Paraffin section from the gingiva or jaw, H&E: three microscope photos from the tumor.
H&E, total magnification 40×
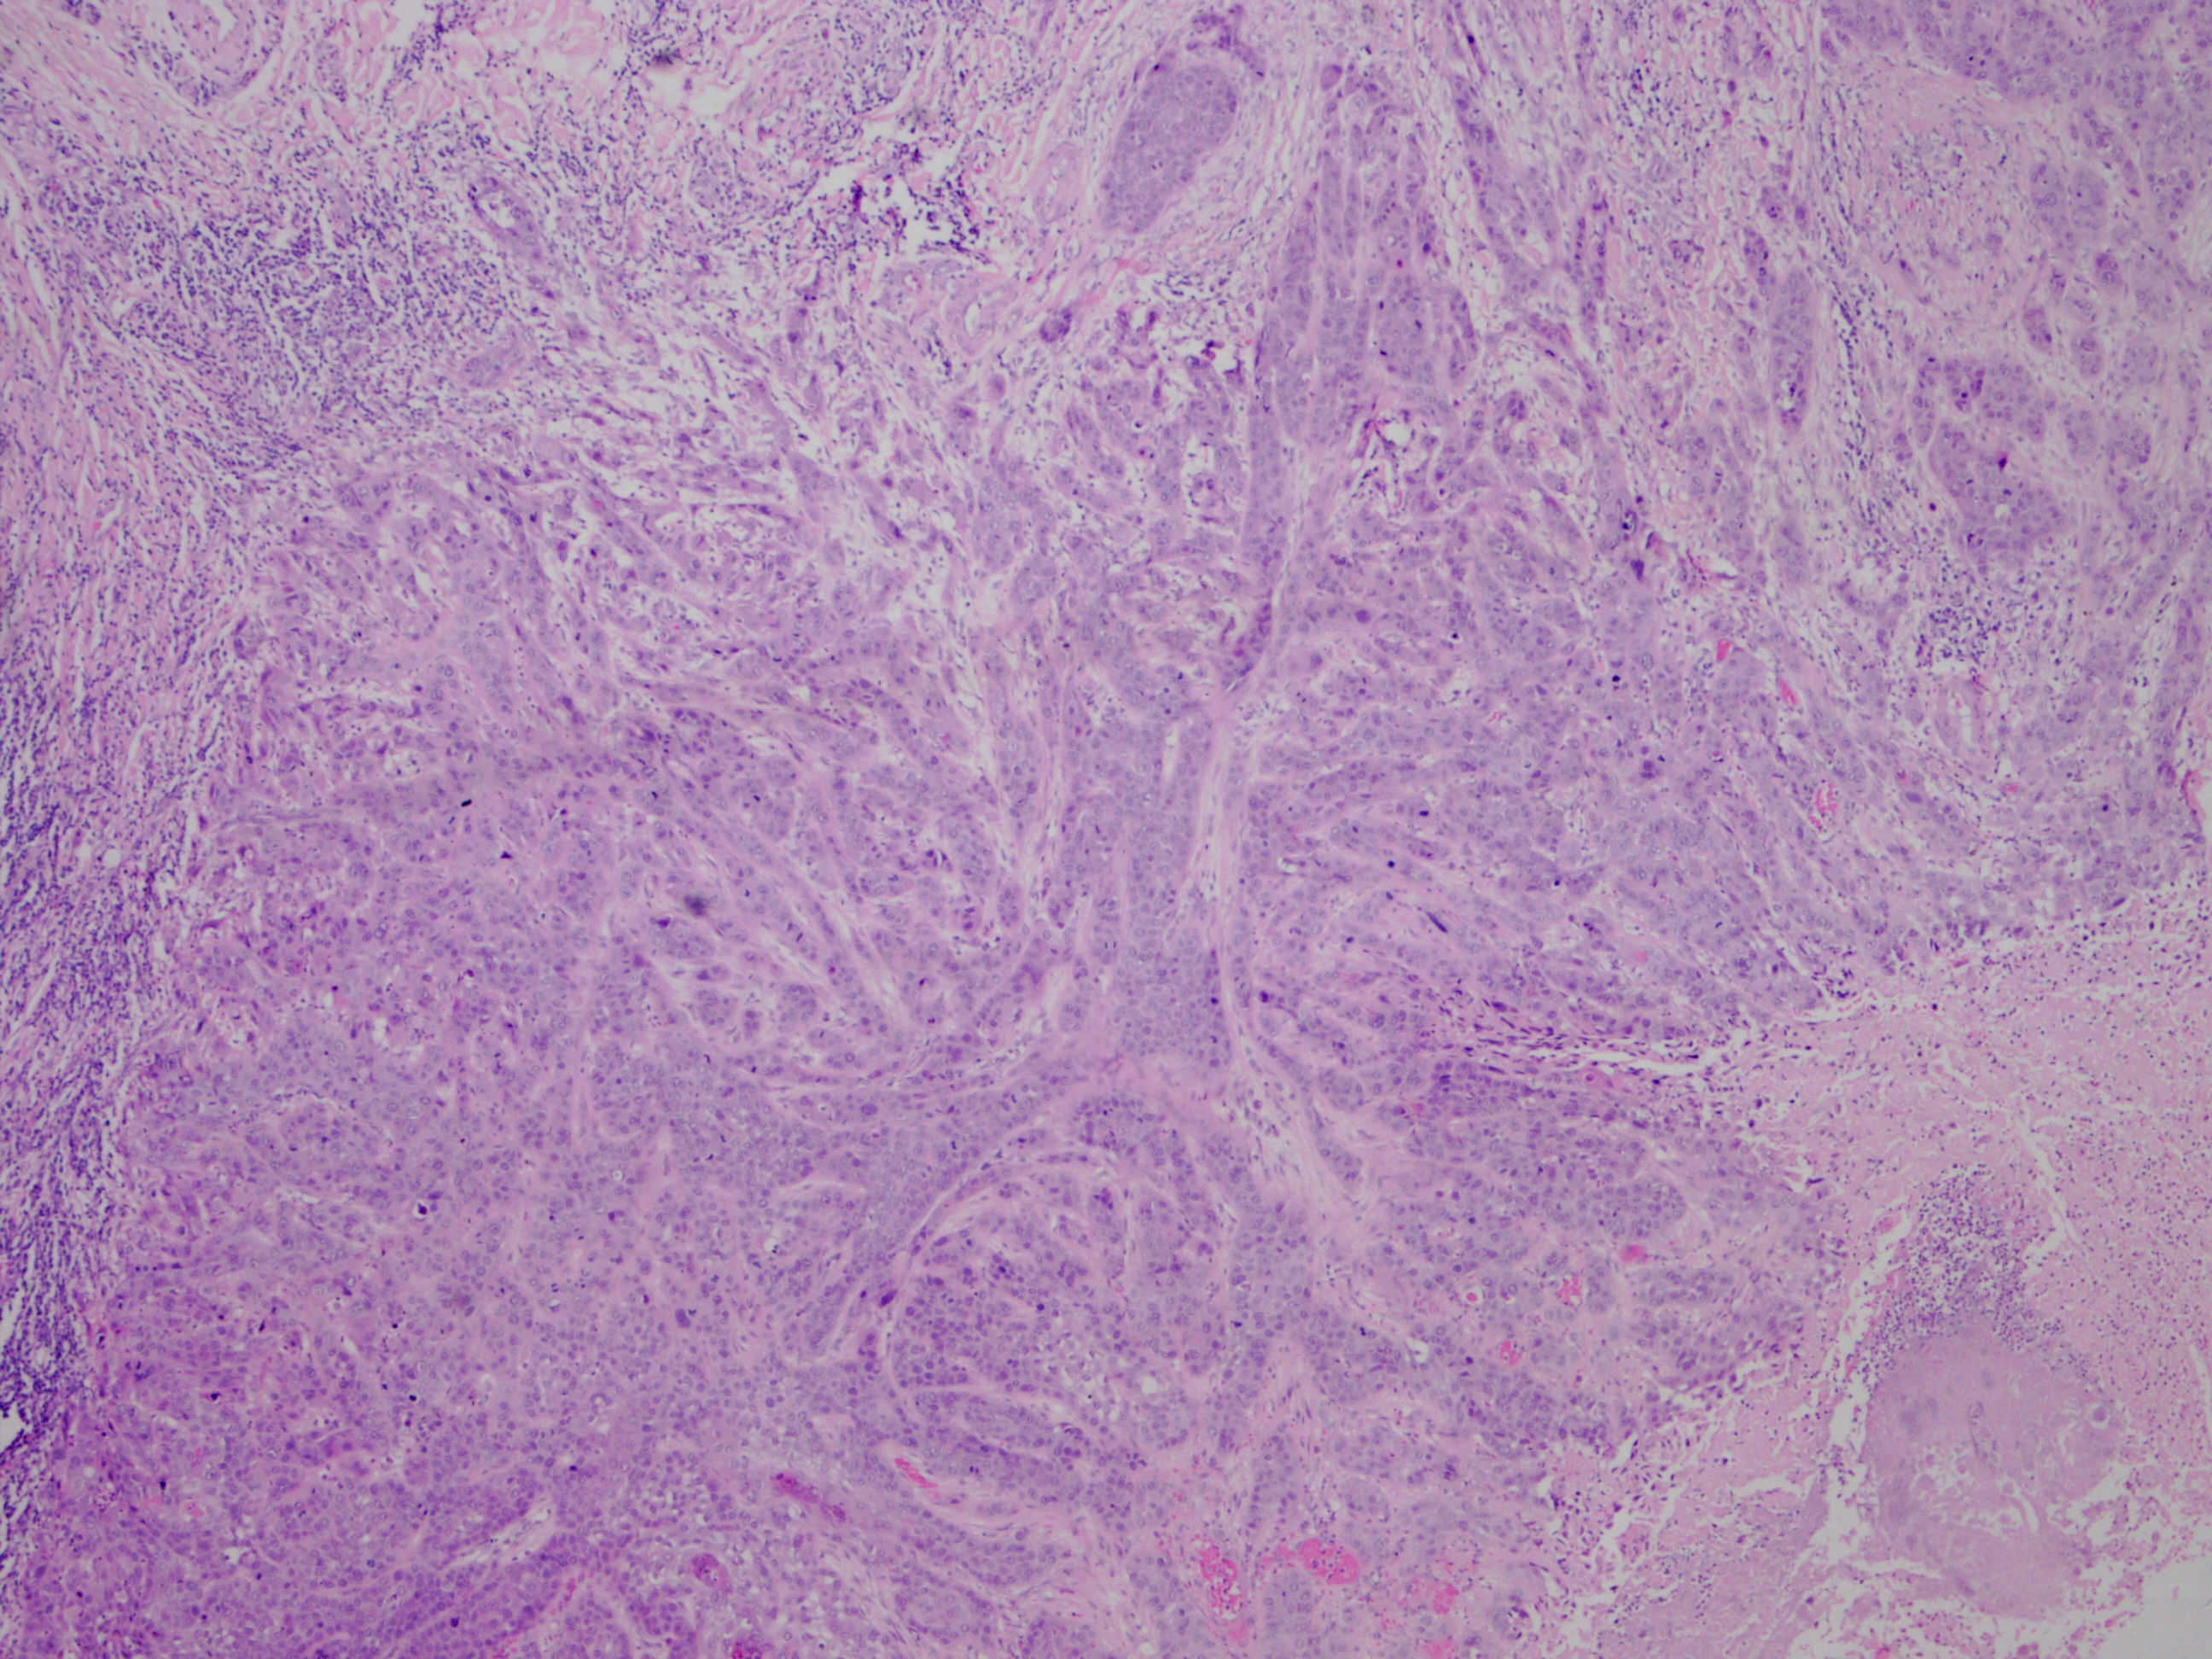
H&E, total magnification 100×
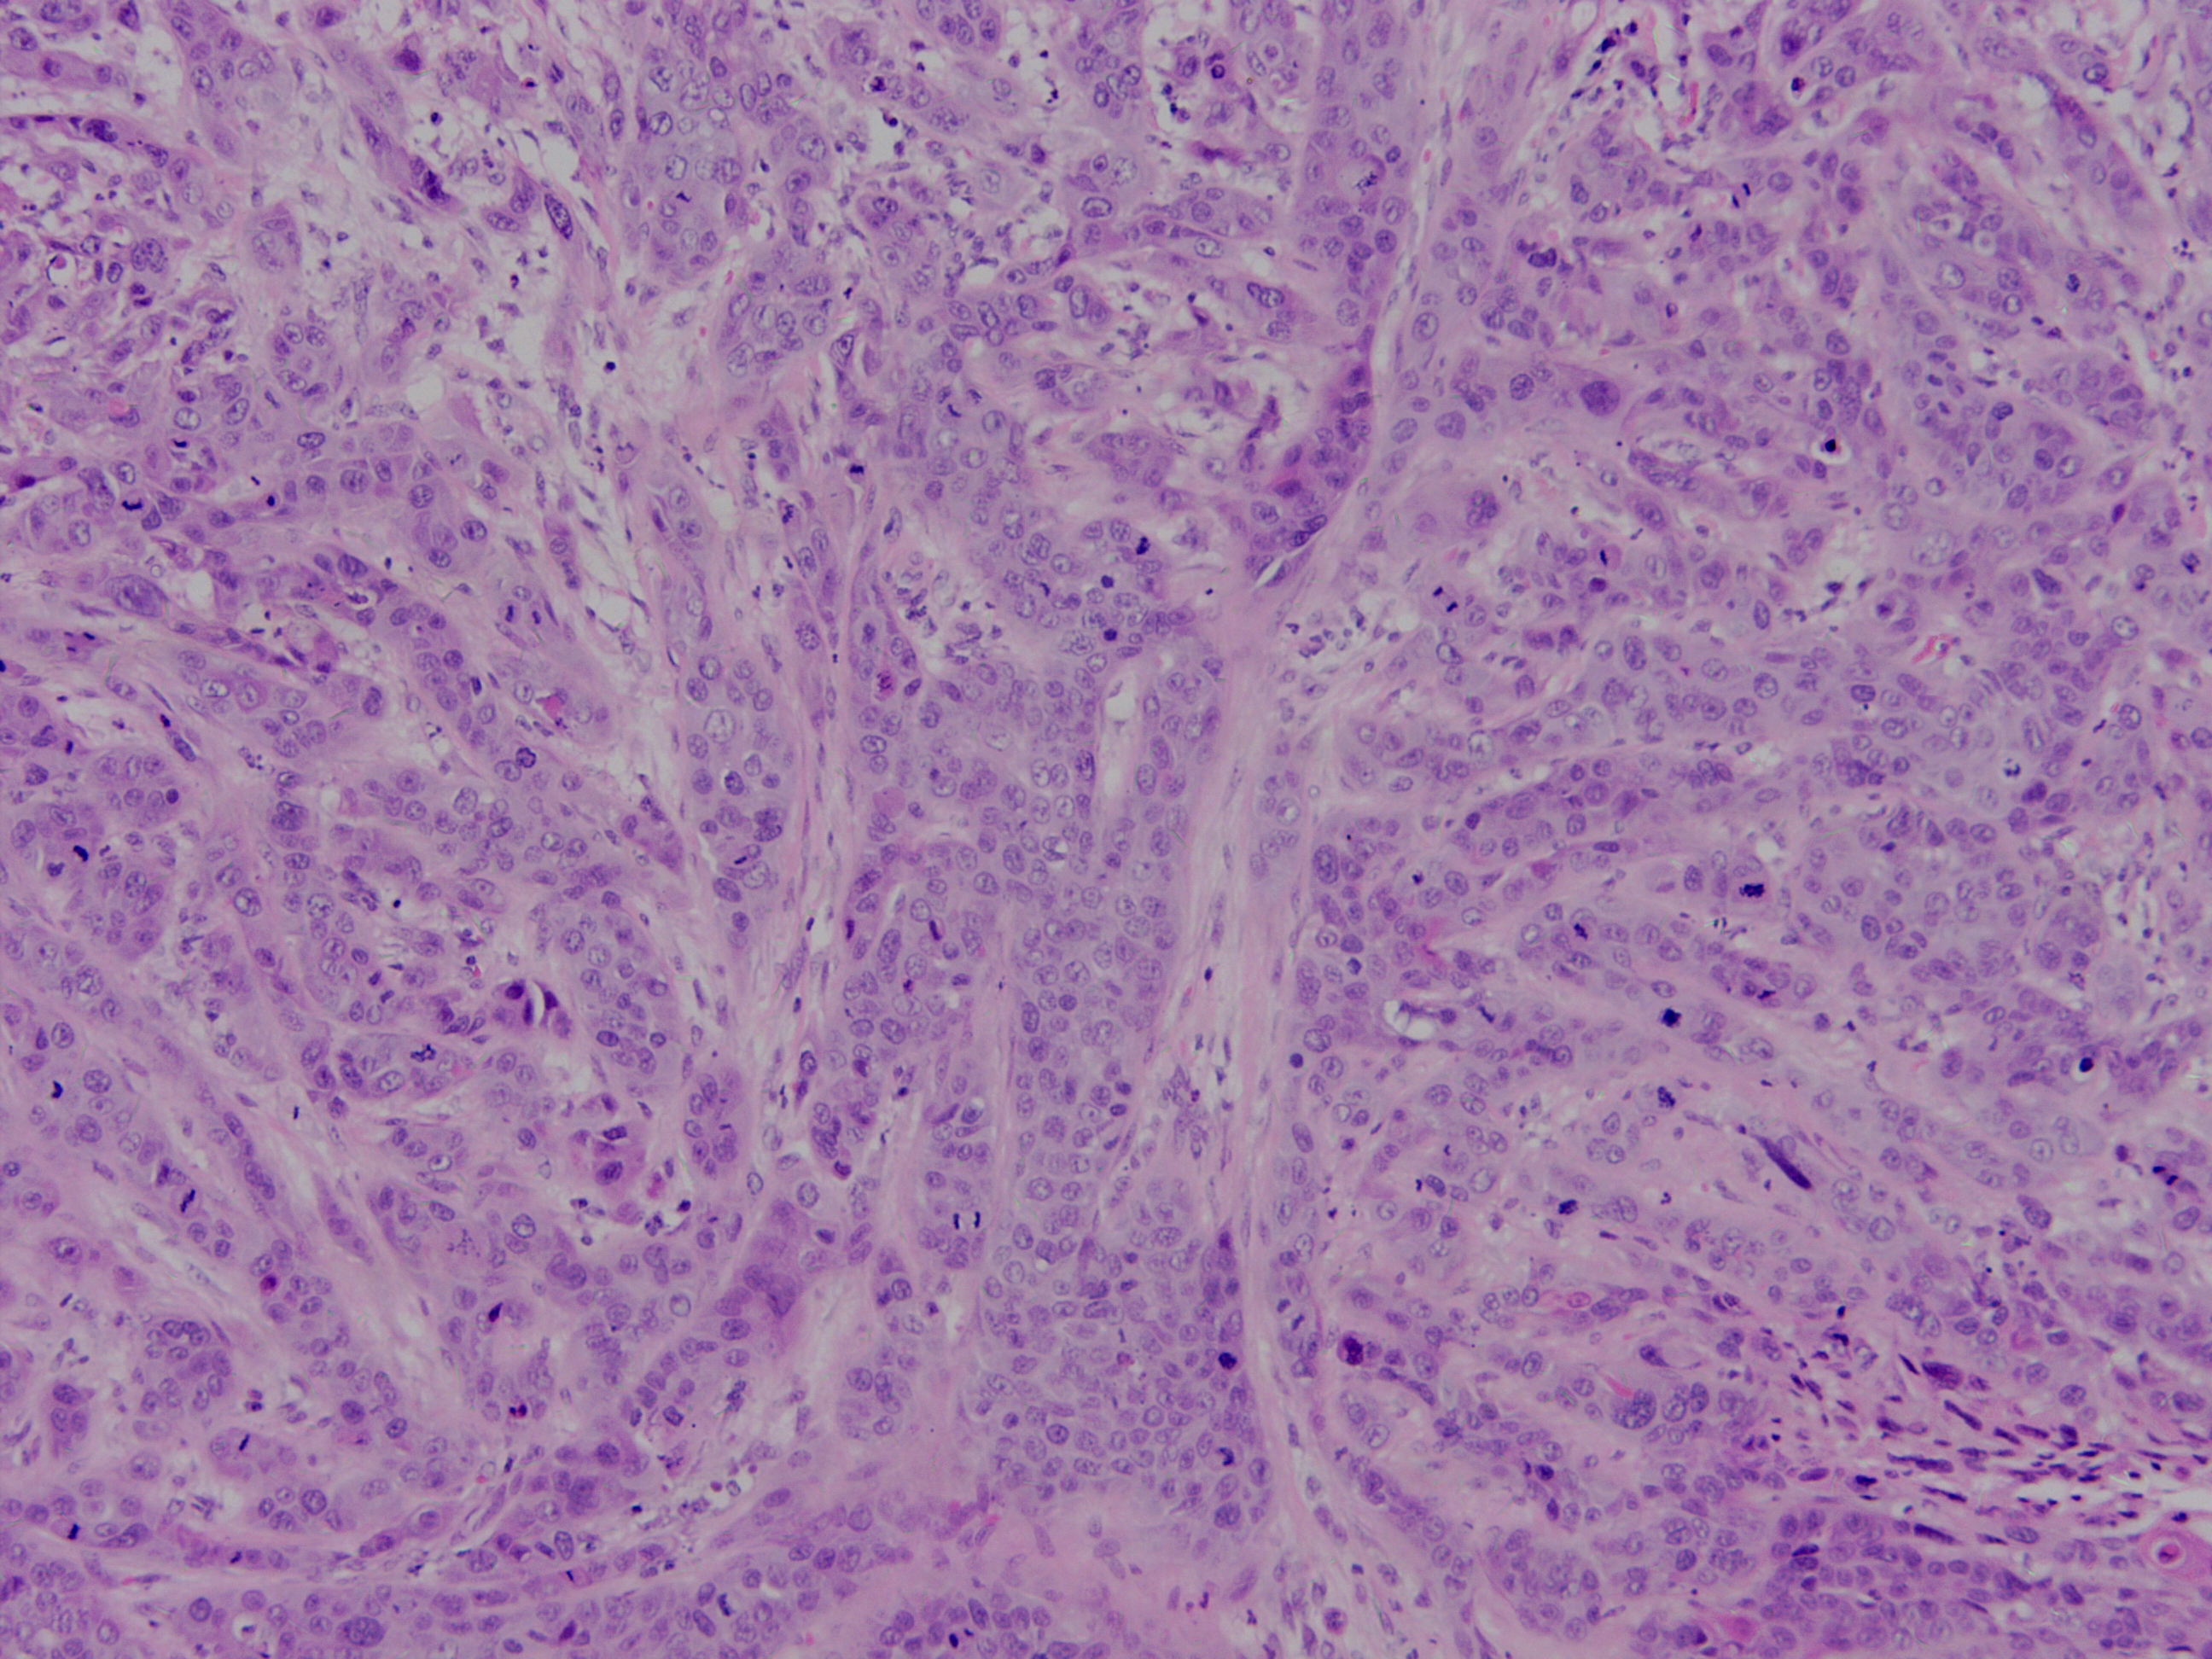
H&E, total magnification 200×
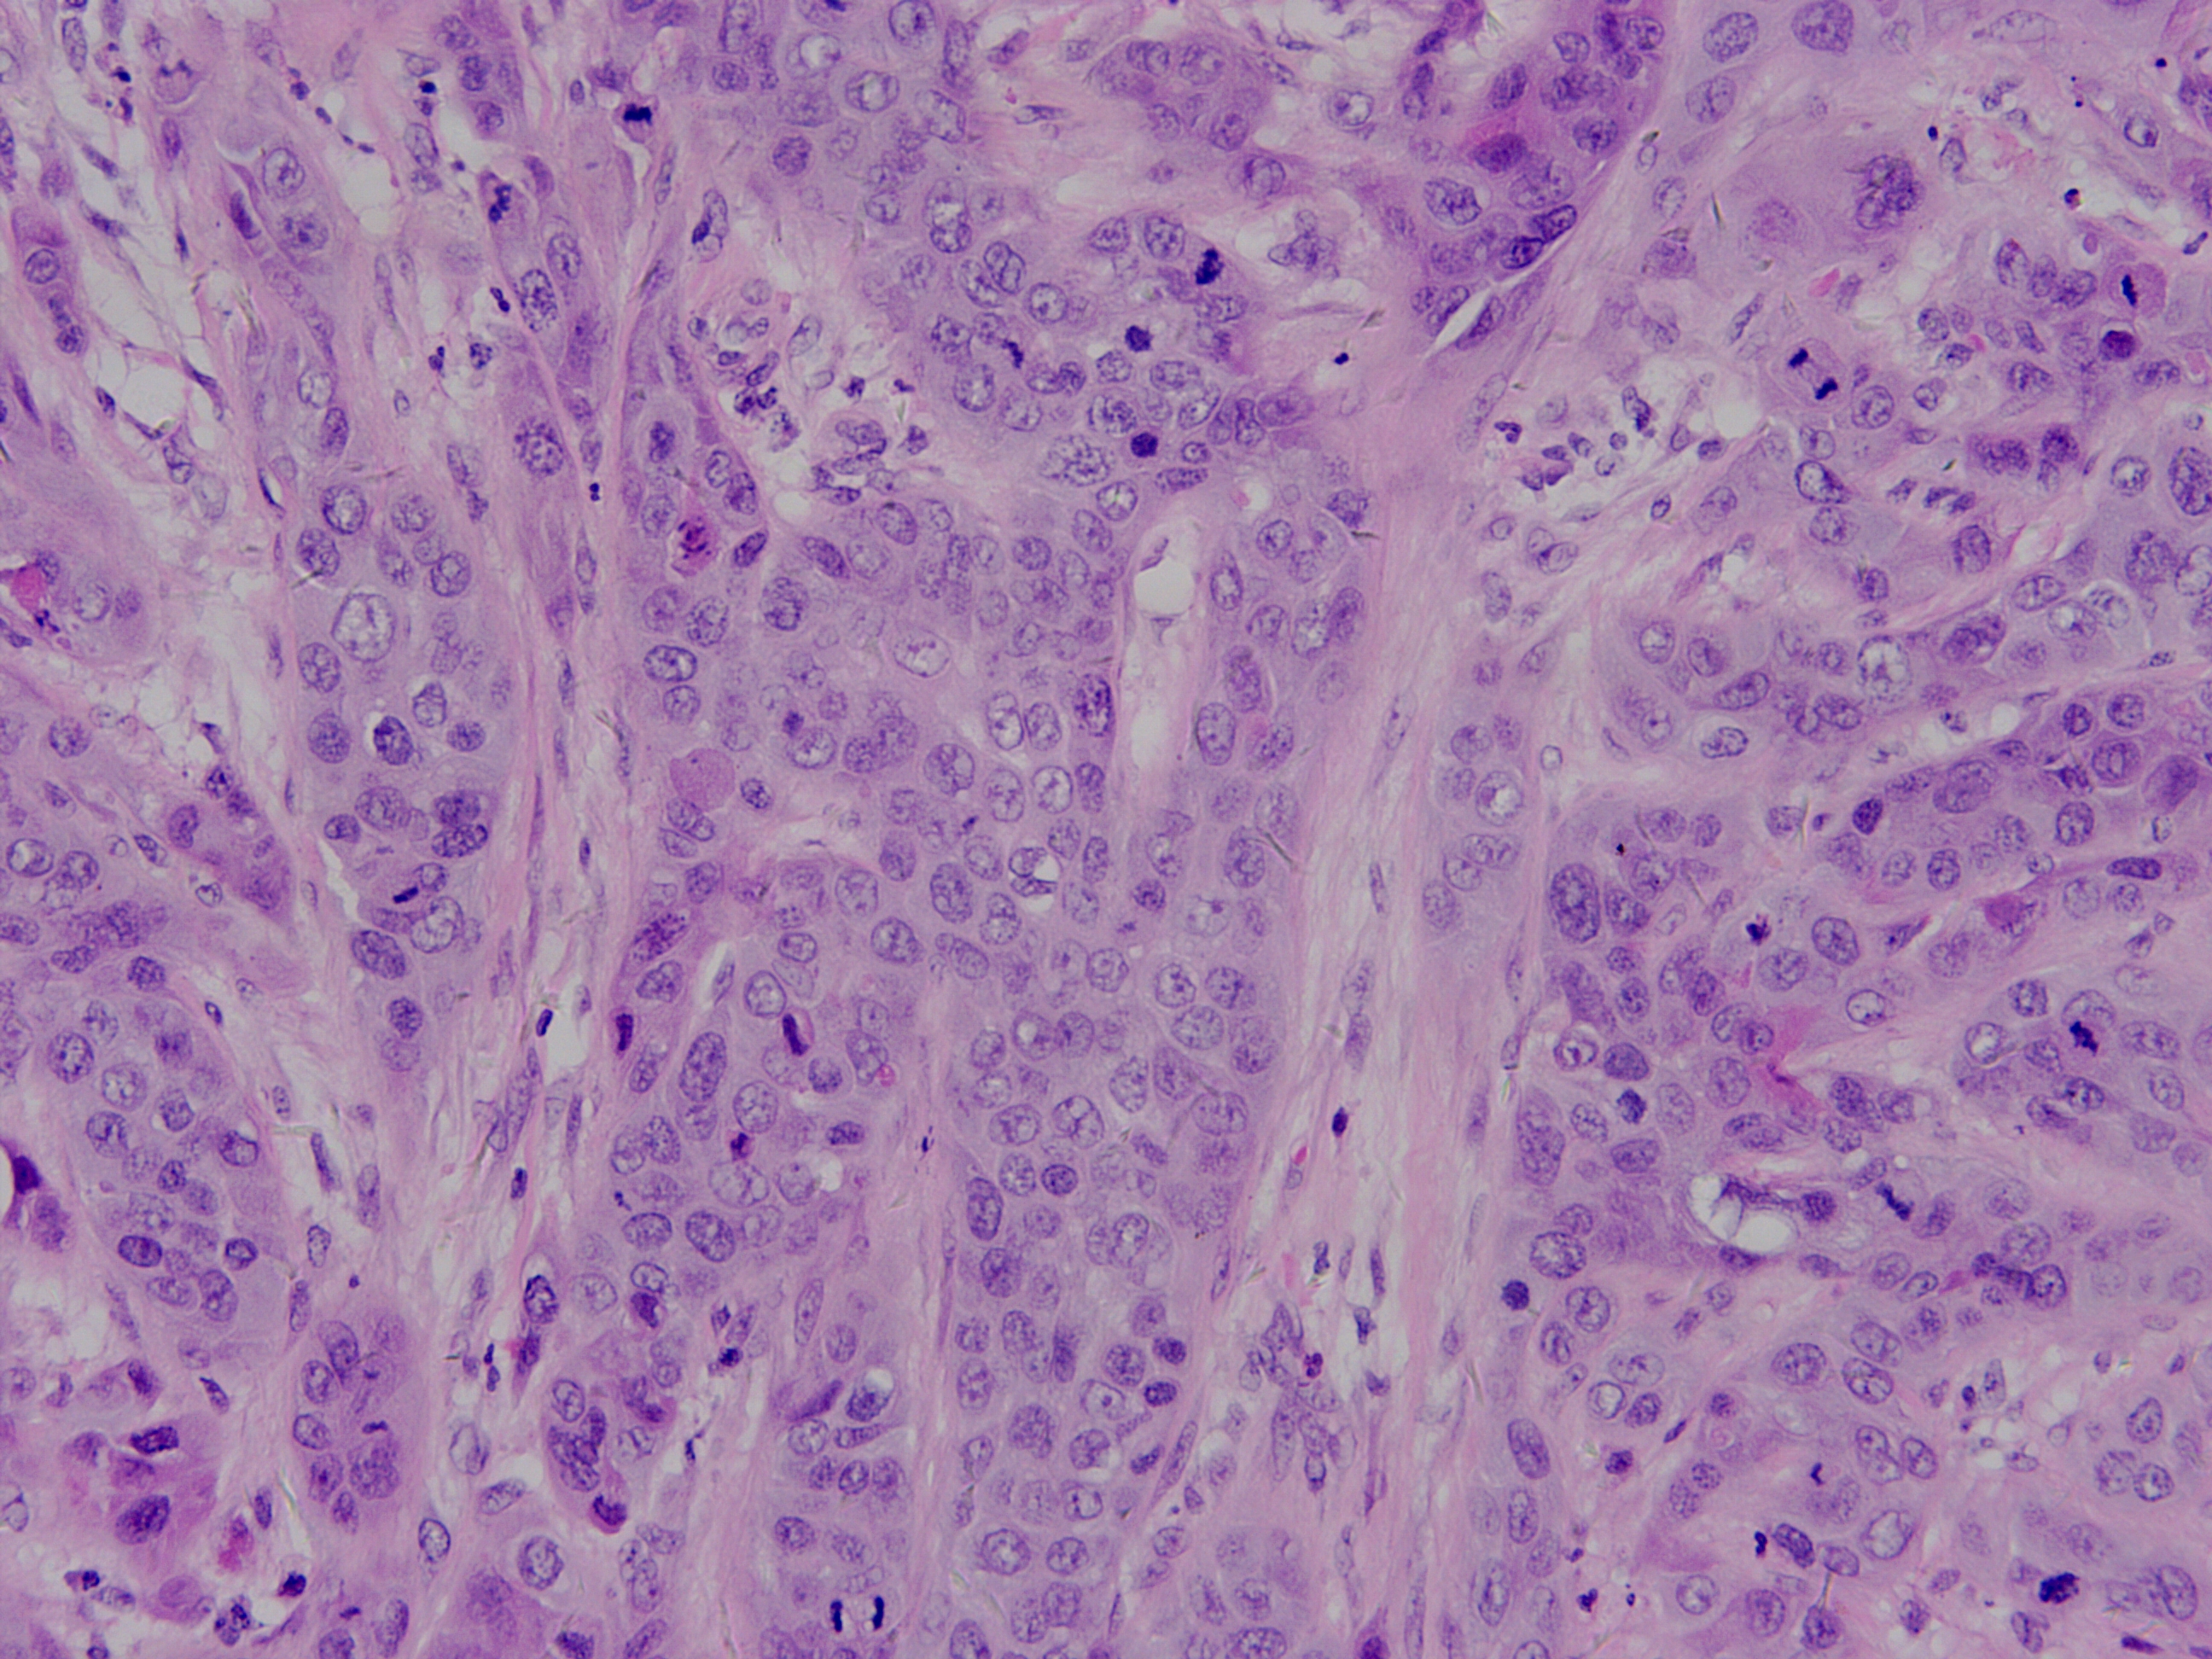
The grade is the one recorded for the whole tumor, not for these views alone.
The tumor was diagnosed as squamous cell carcinoma, moderately differentiated.